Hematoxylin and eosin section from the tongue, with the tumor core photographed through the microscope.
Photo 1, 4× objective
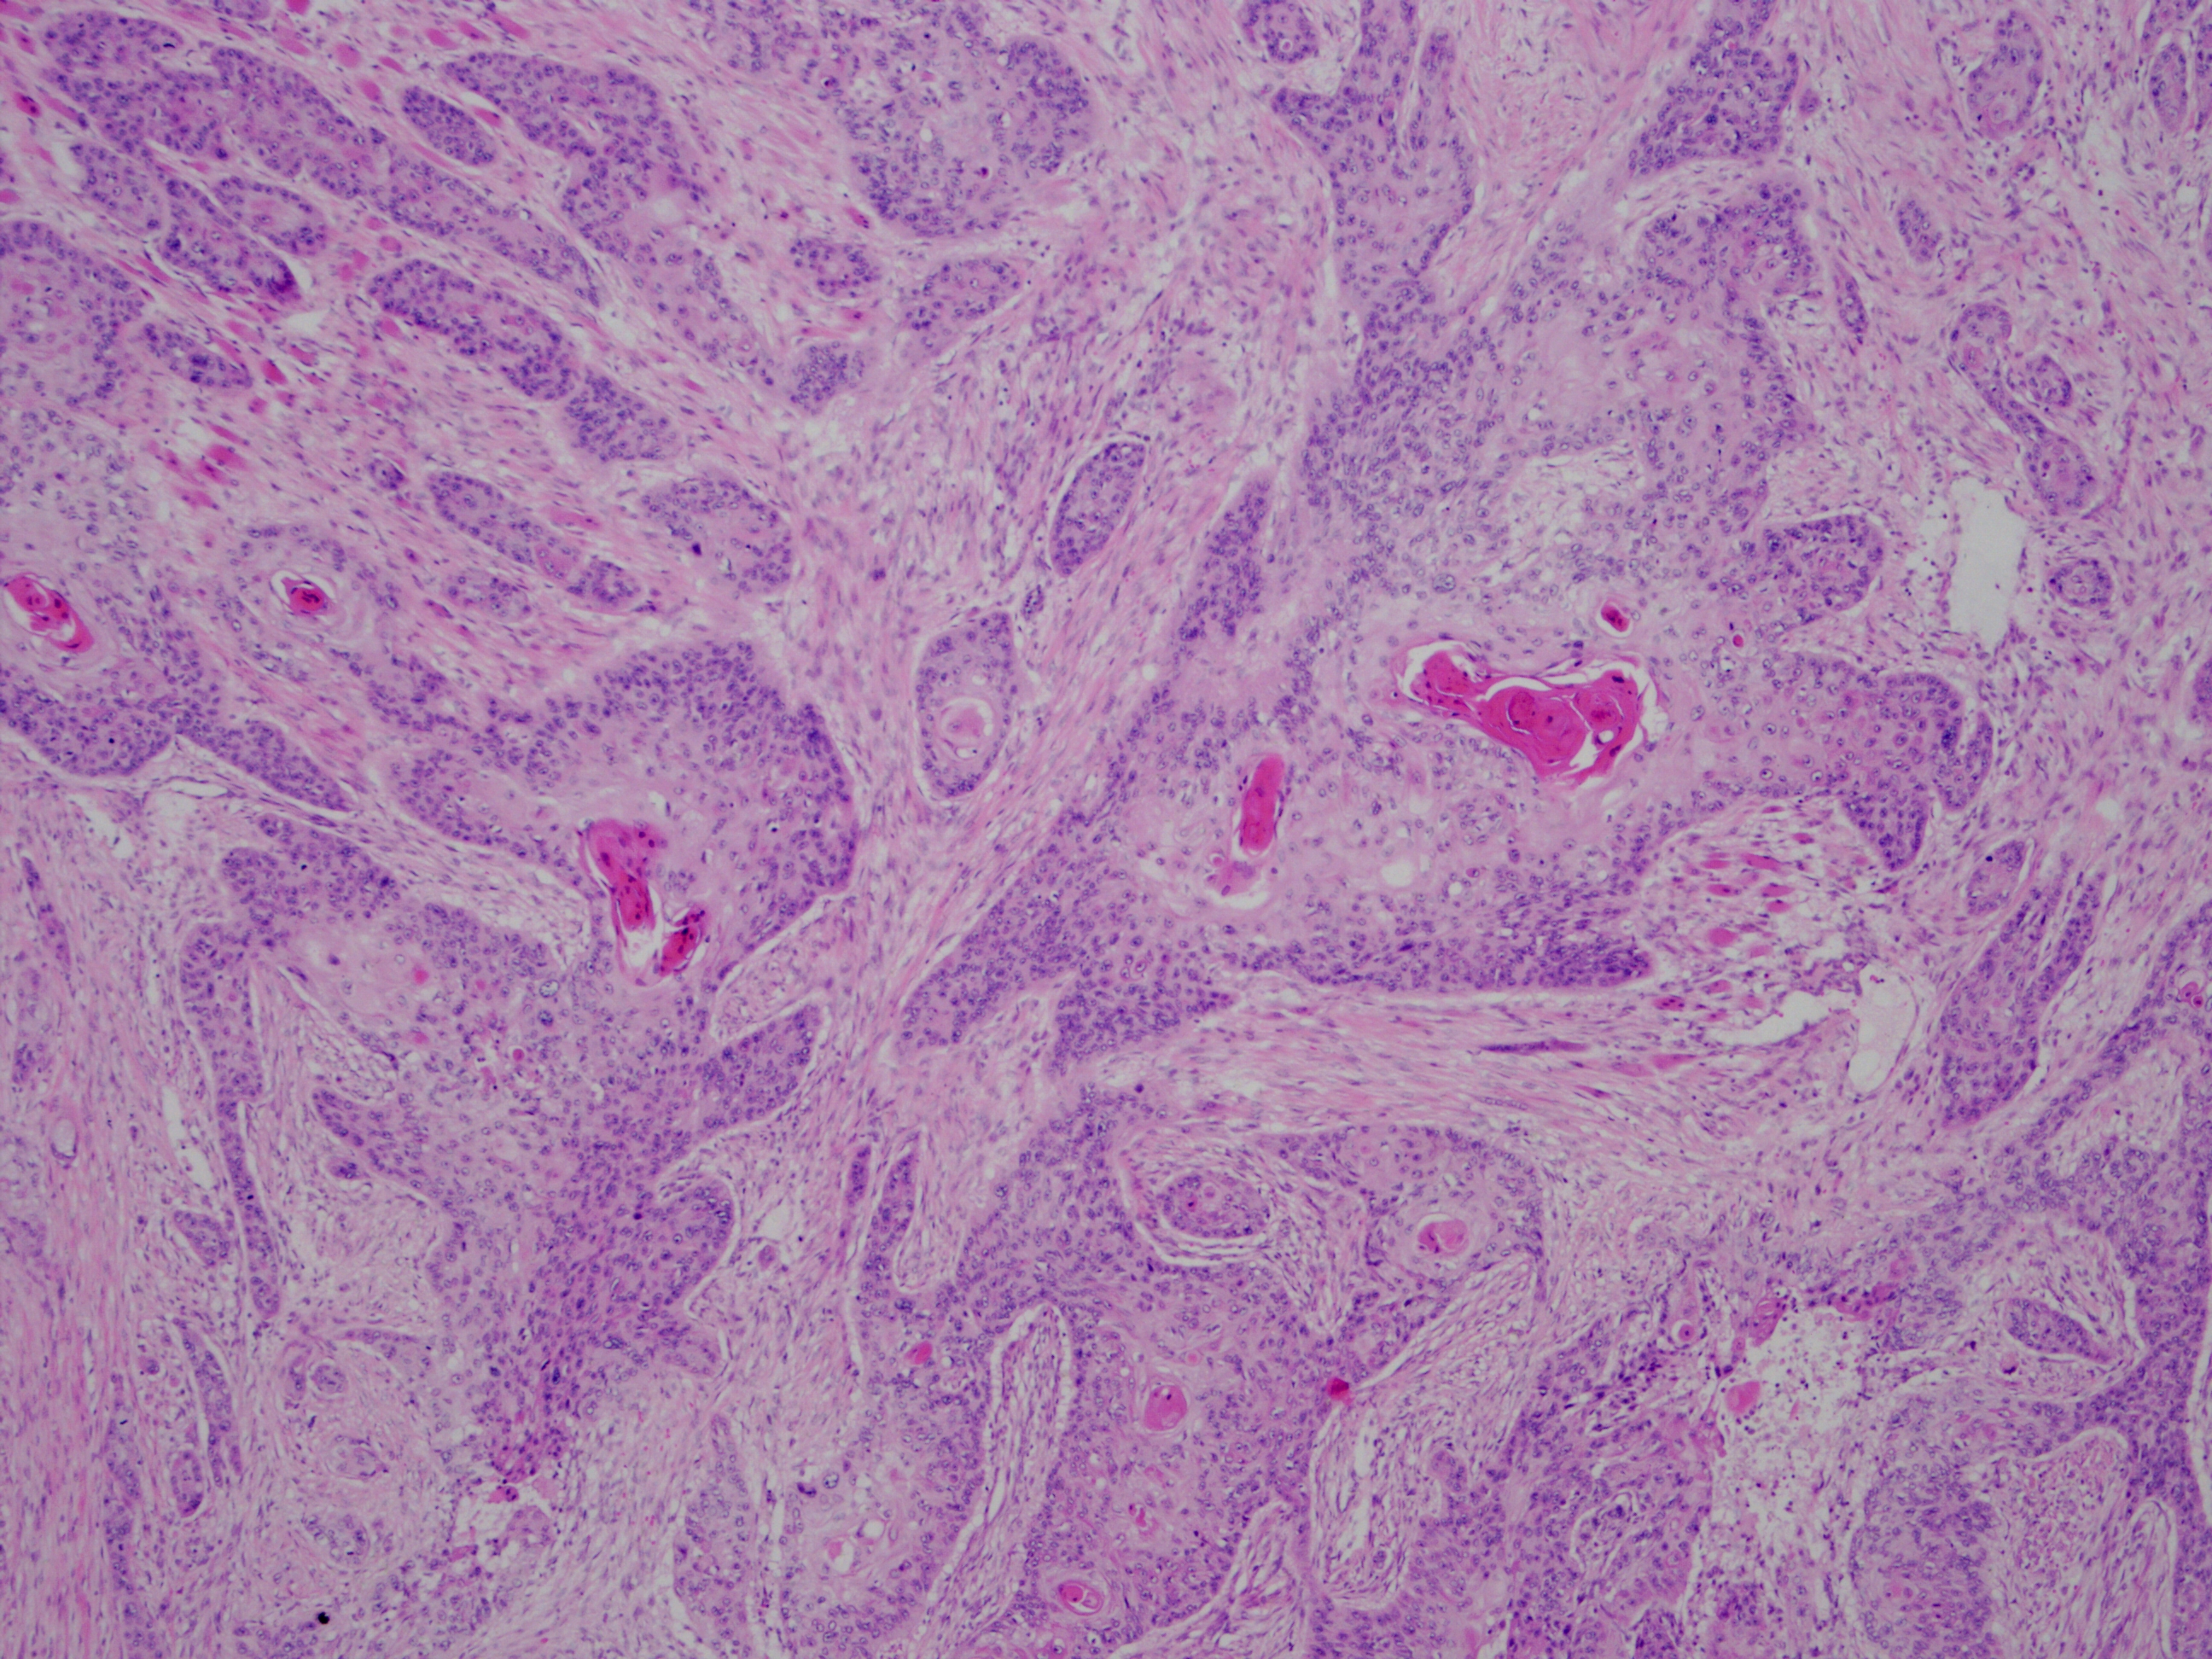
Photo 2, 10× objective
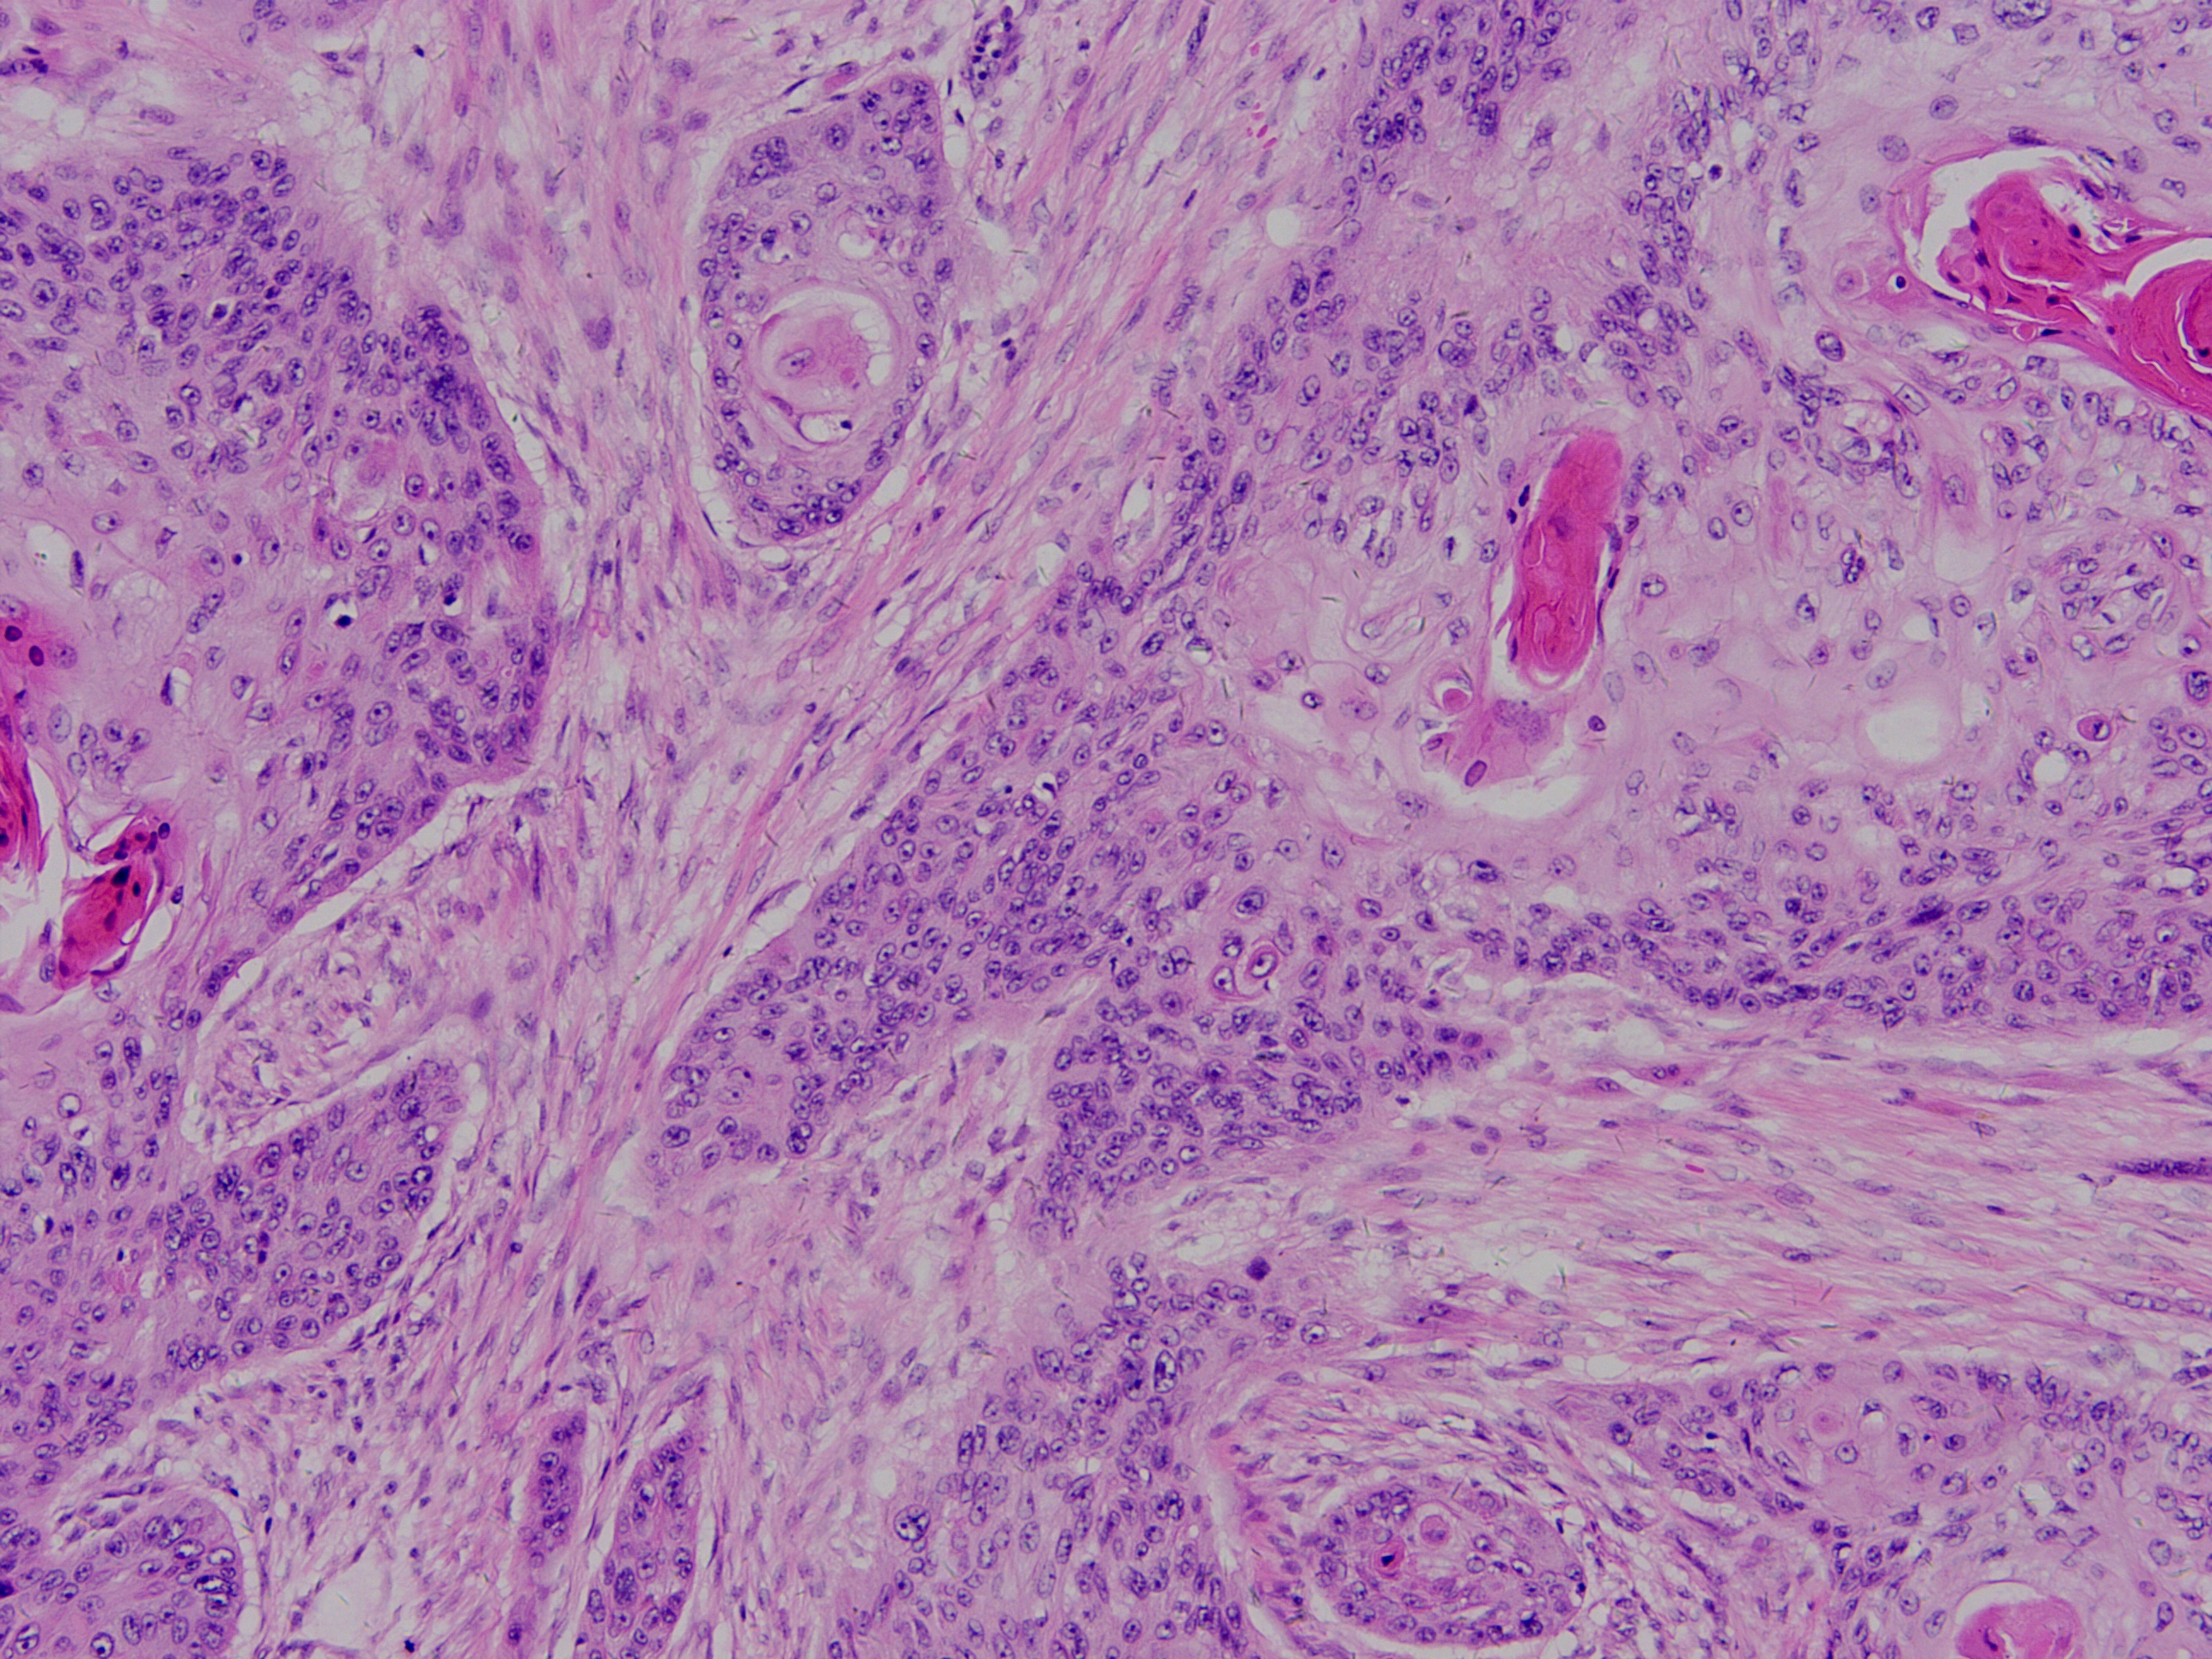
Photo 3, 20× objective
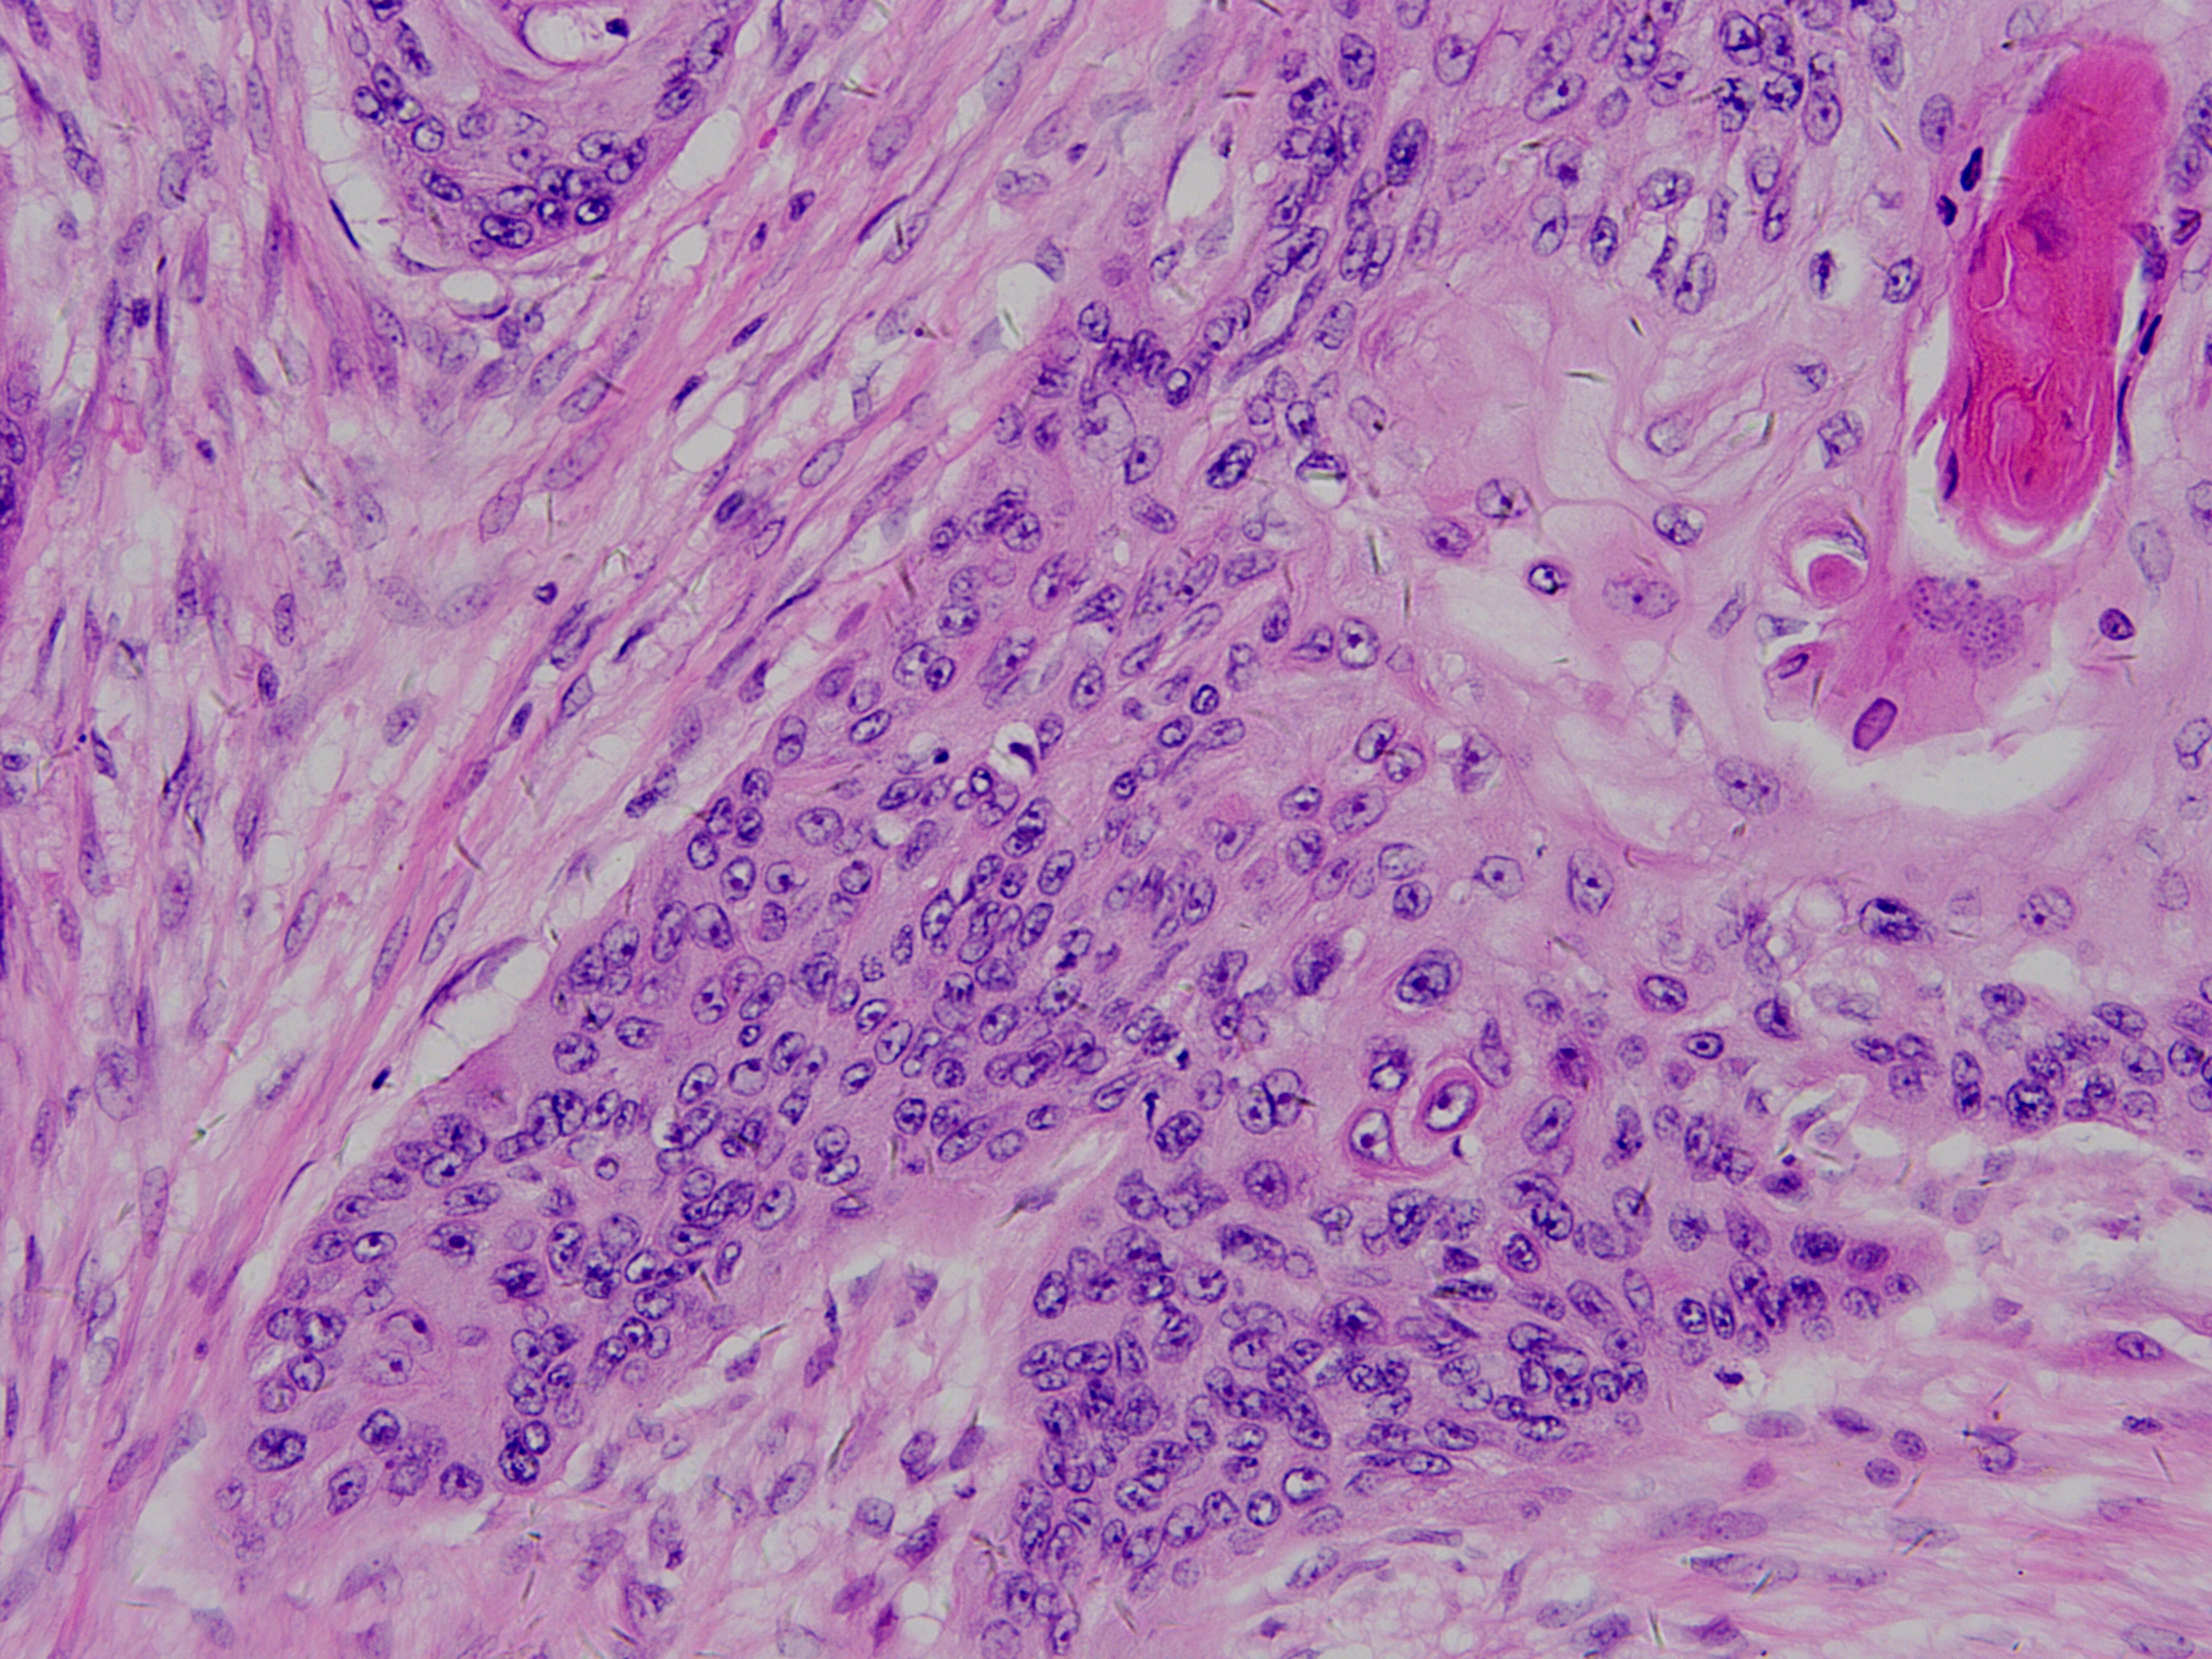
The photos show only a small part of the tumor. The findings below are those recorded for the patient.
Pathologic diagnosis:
Oral squamous cell carcinoma, well differentiated.
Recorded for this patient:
The patient's record lists lymph node metastasis. No evidence of intravascular tumor emboli or perineural invasion is recorded. The surgical margin was recorded as clear of tumor.